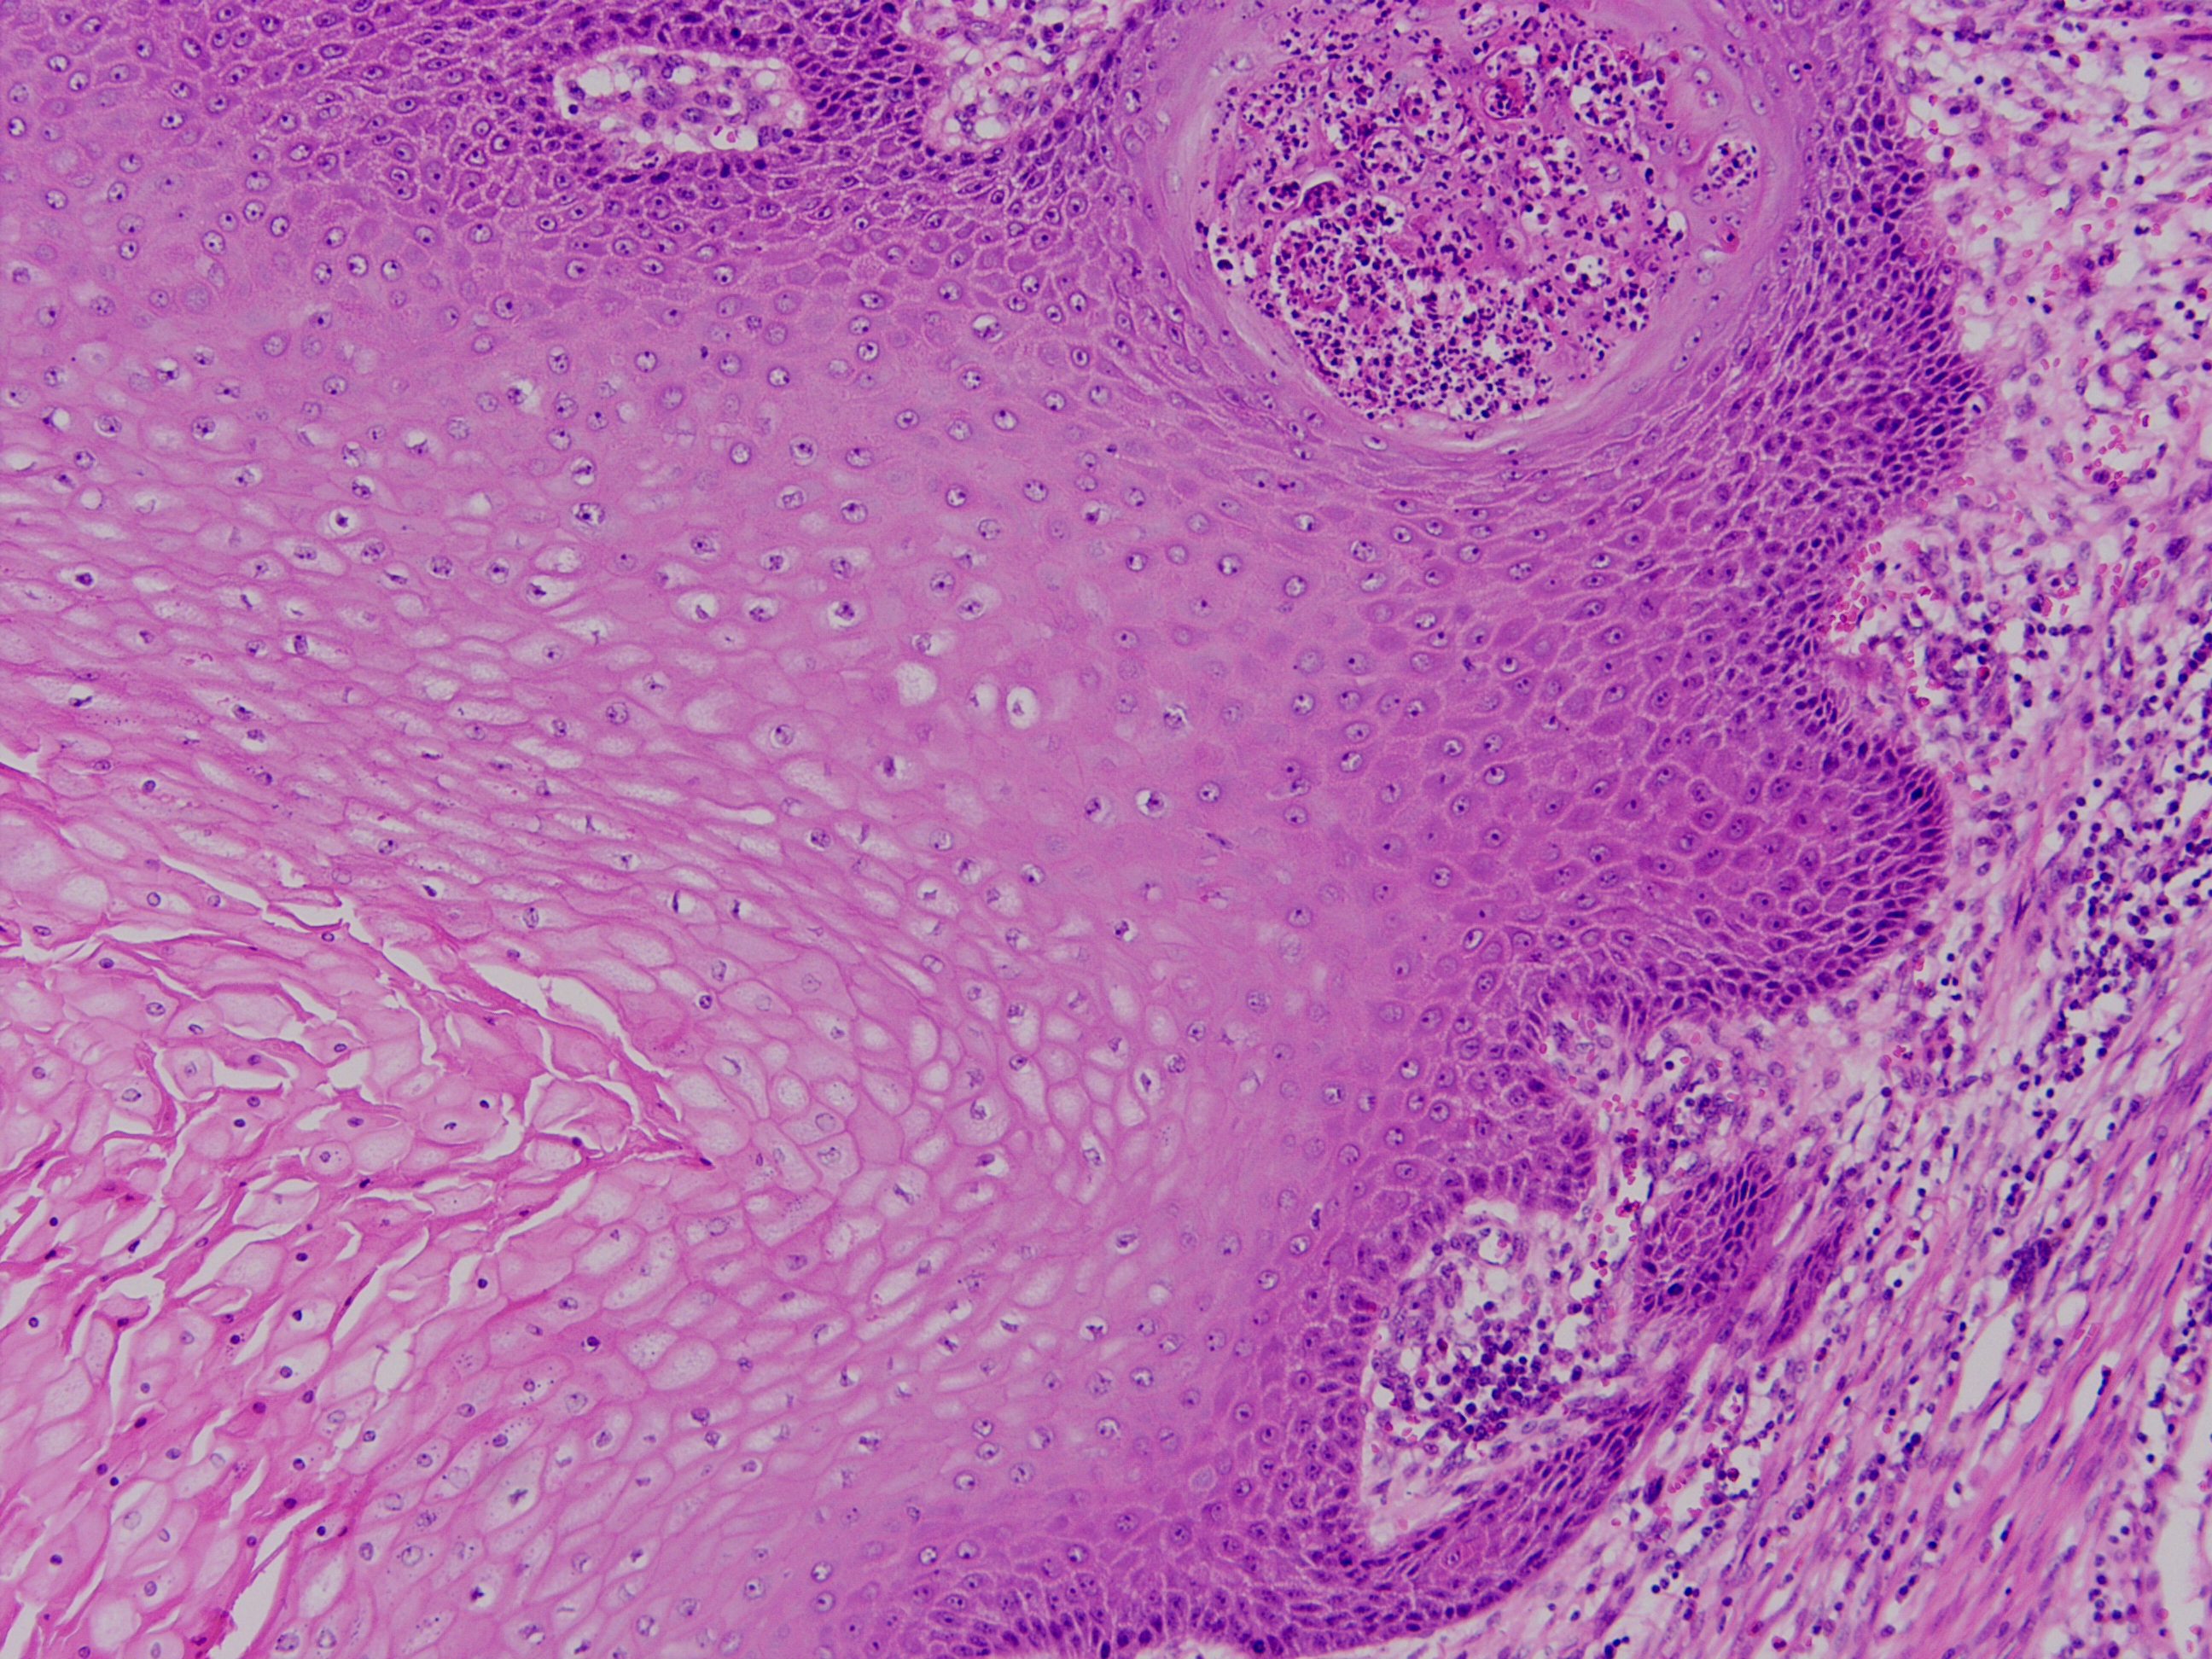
Figure 1. H&E, 10x objective.
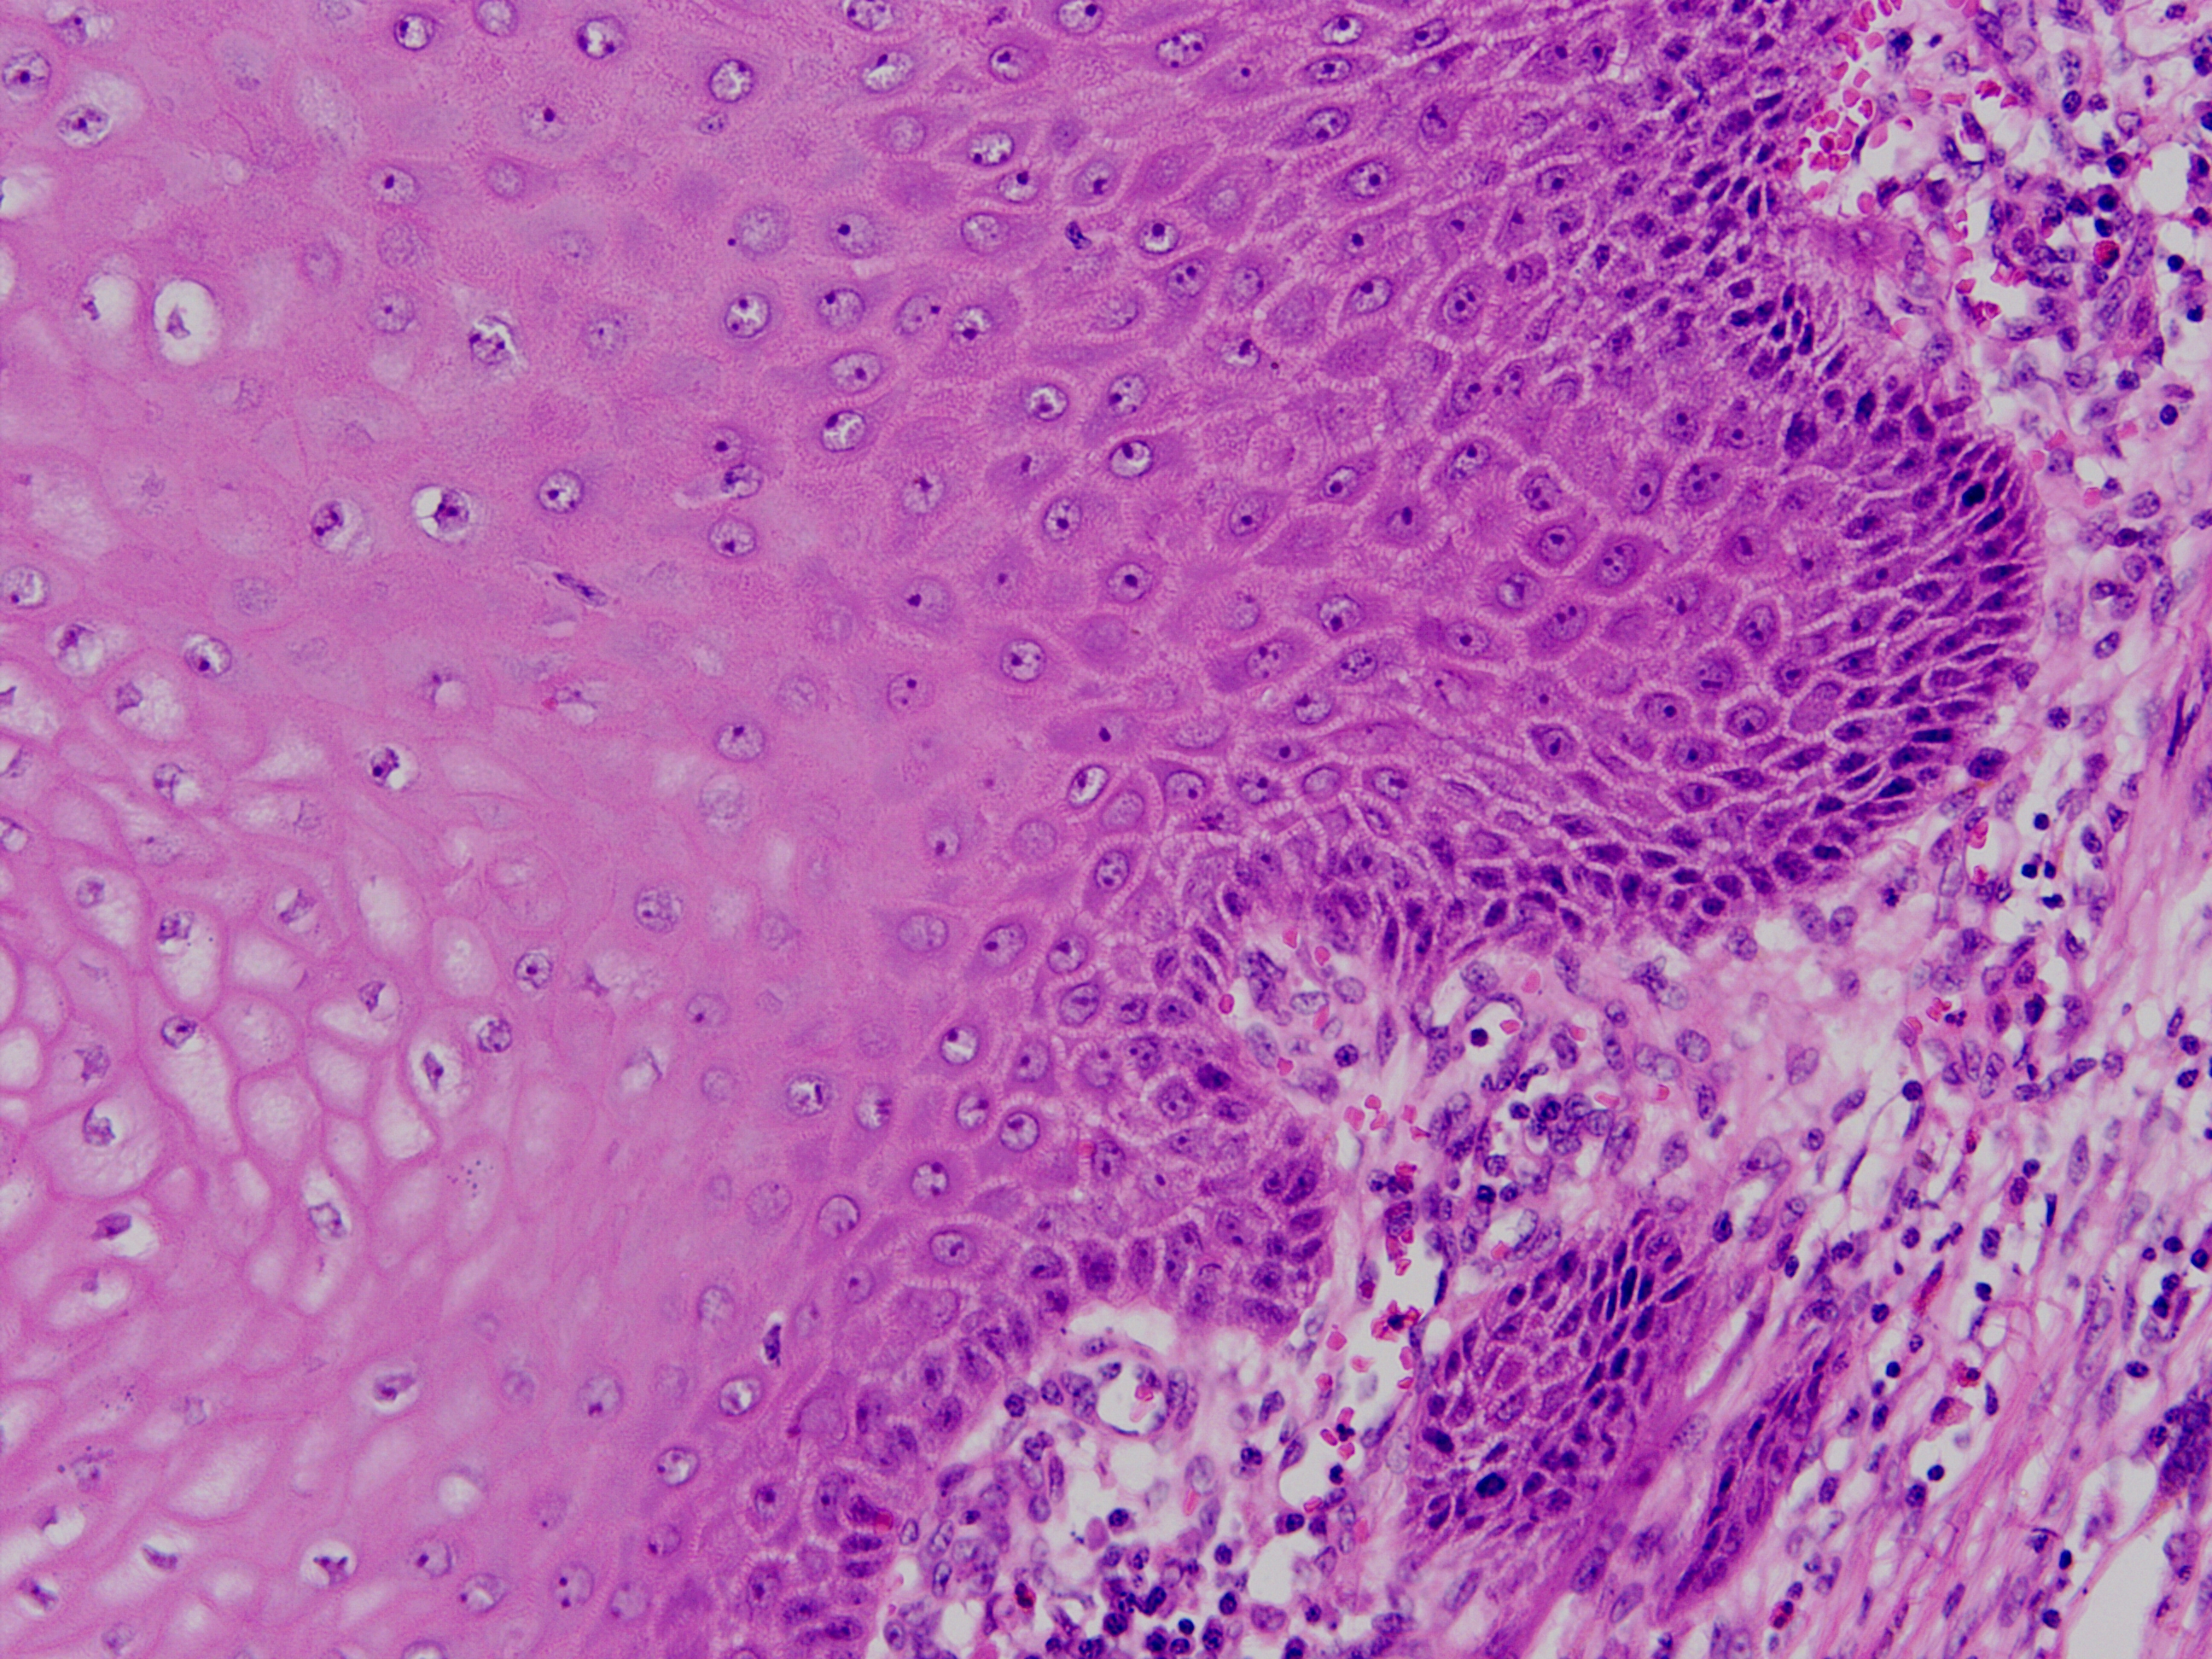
Figure 2. H&E, 20x objective.
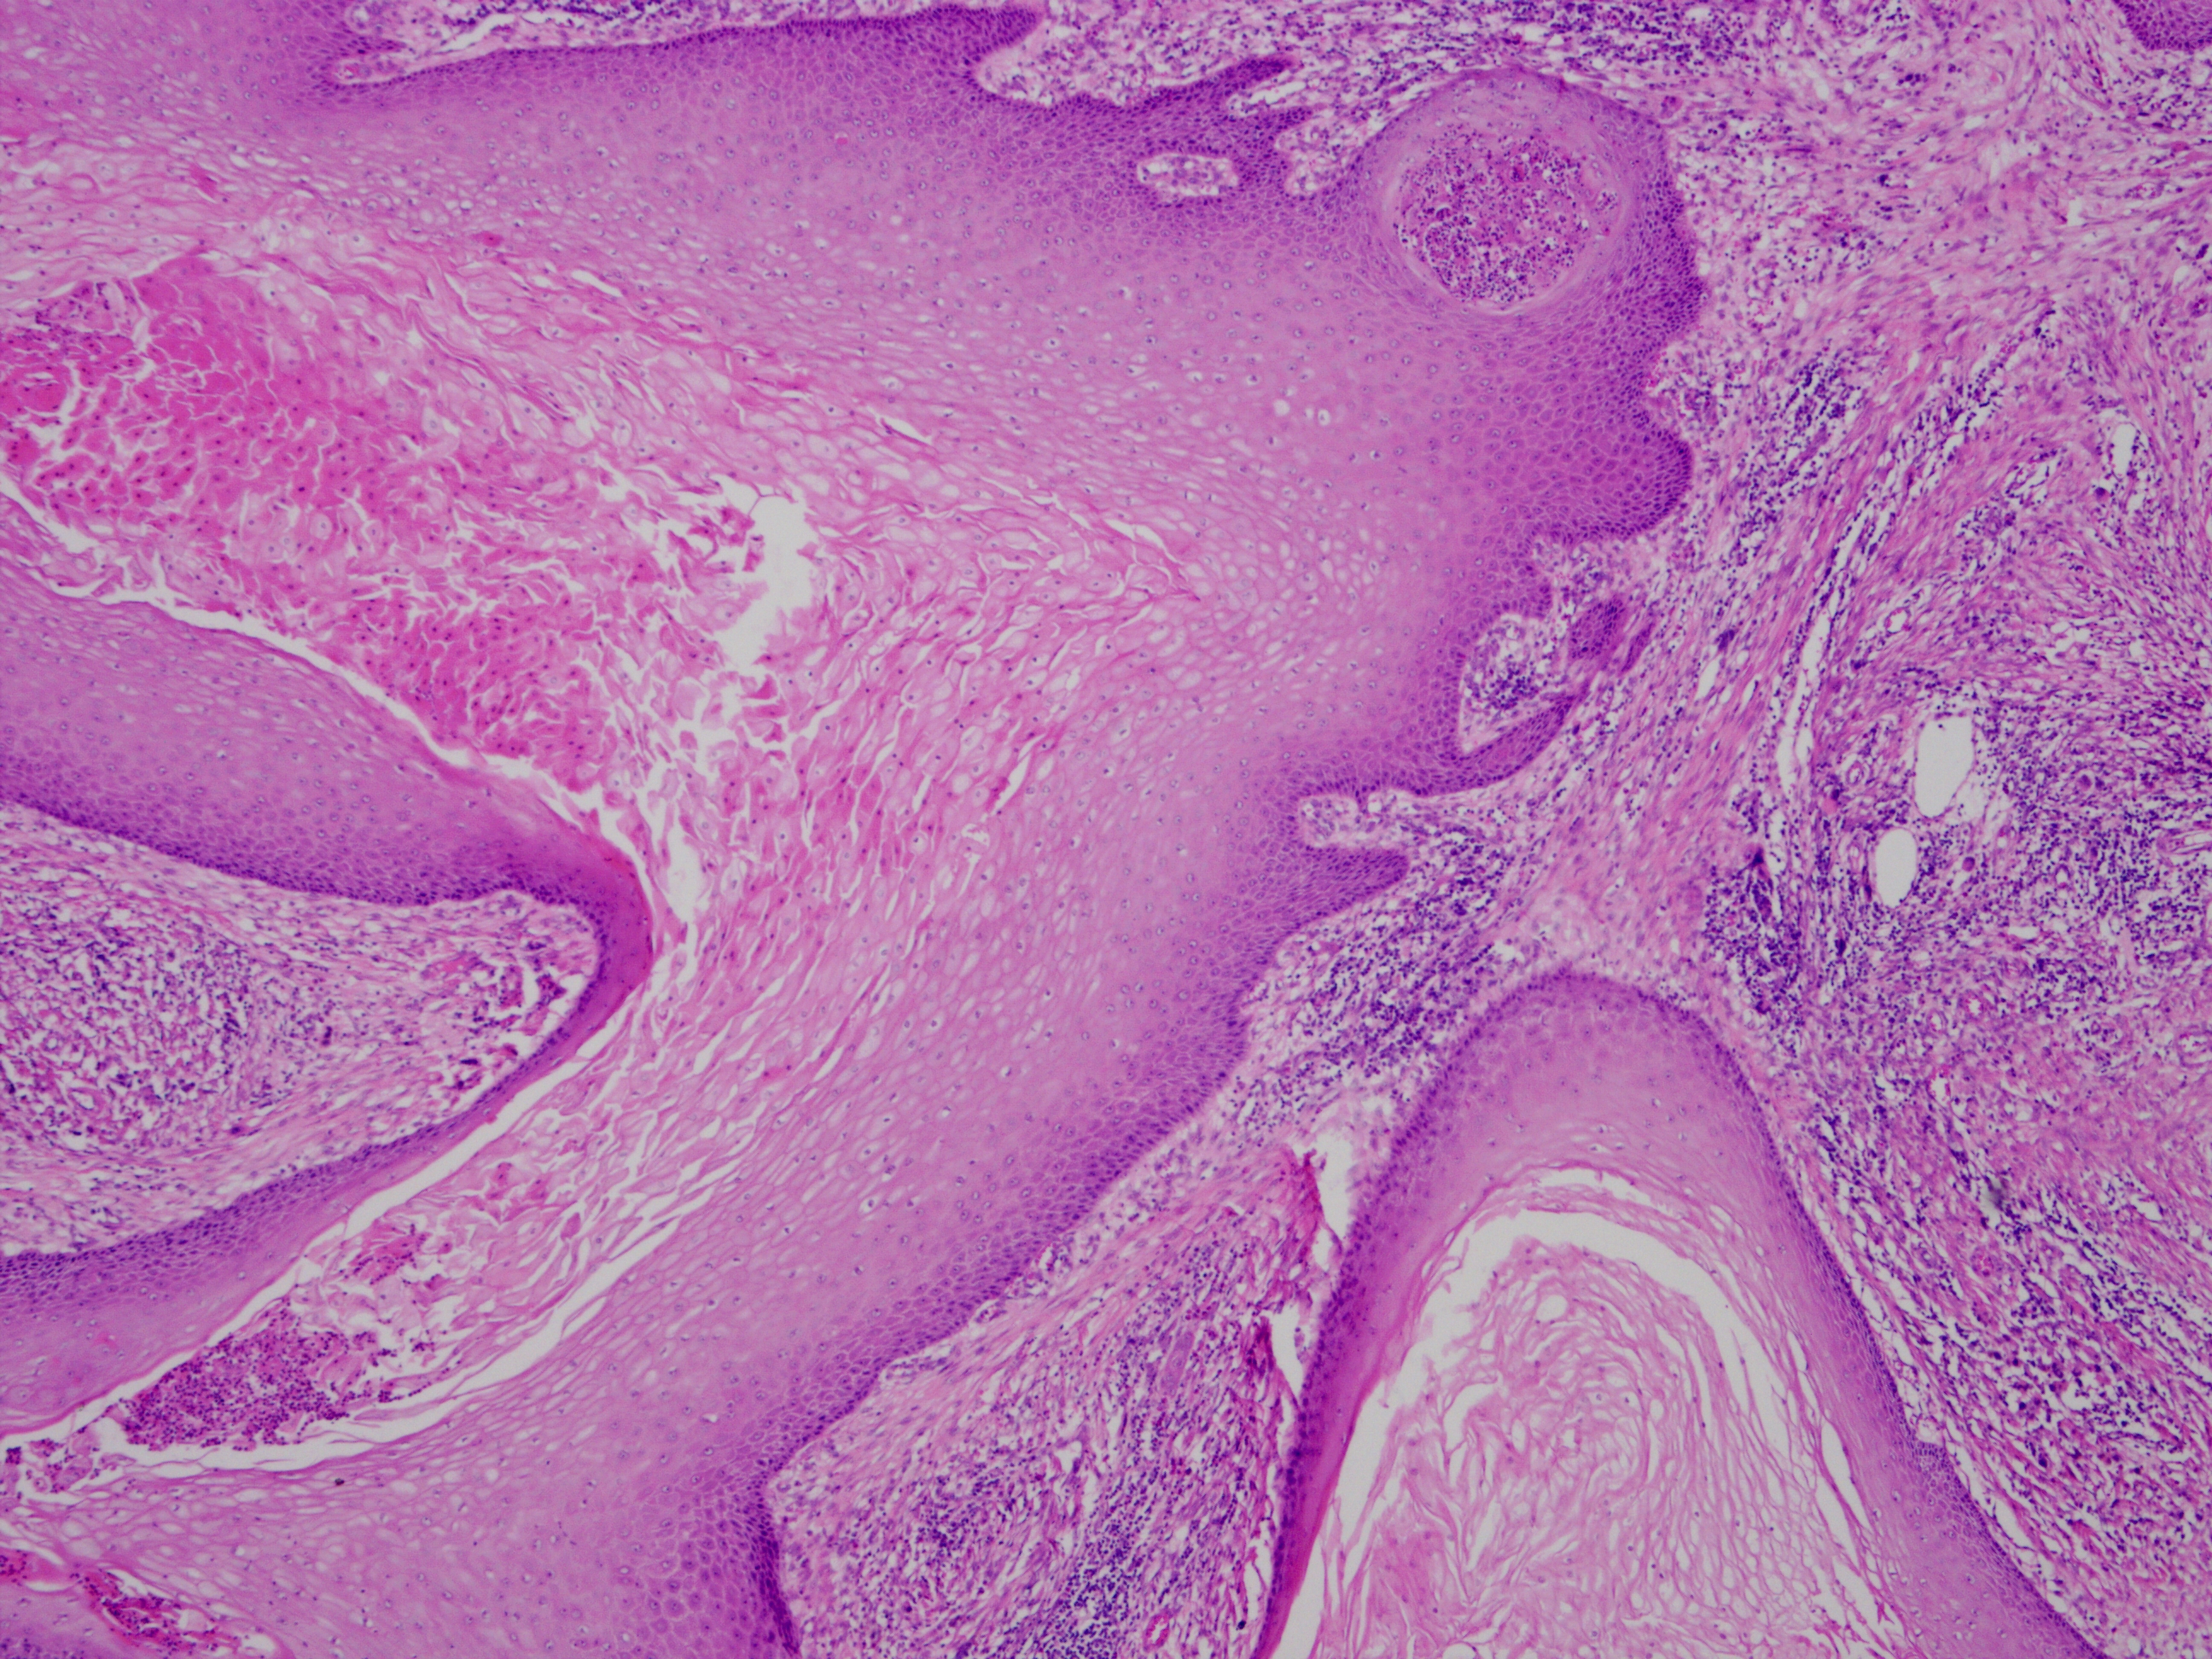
Figure 3. H&E, 4x objective.
Paraffin section from the tongue, H&E: three views of one area from the center of the lesion.
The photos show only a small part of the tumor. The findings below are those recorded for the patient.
Diagnosis: squamous cell carcinoma
Histologic grade: well differentiated
Vascular invasion: not recorded
Perineural invasion (PNI): present
Lymph node metastasis: not recorded
Surgical margin: clear of tumor